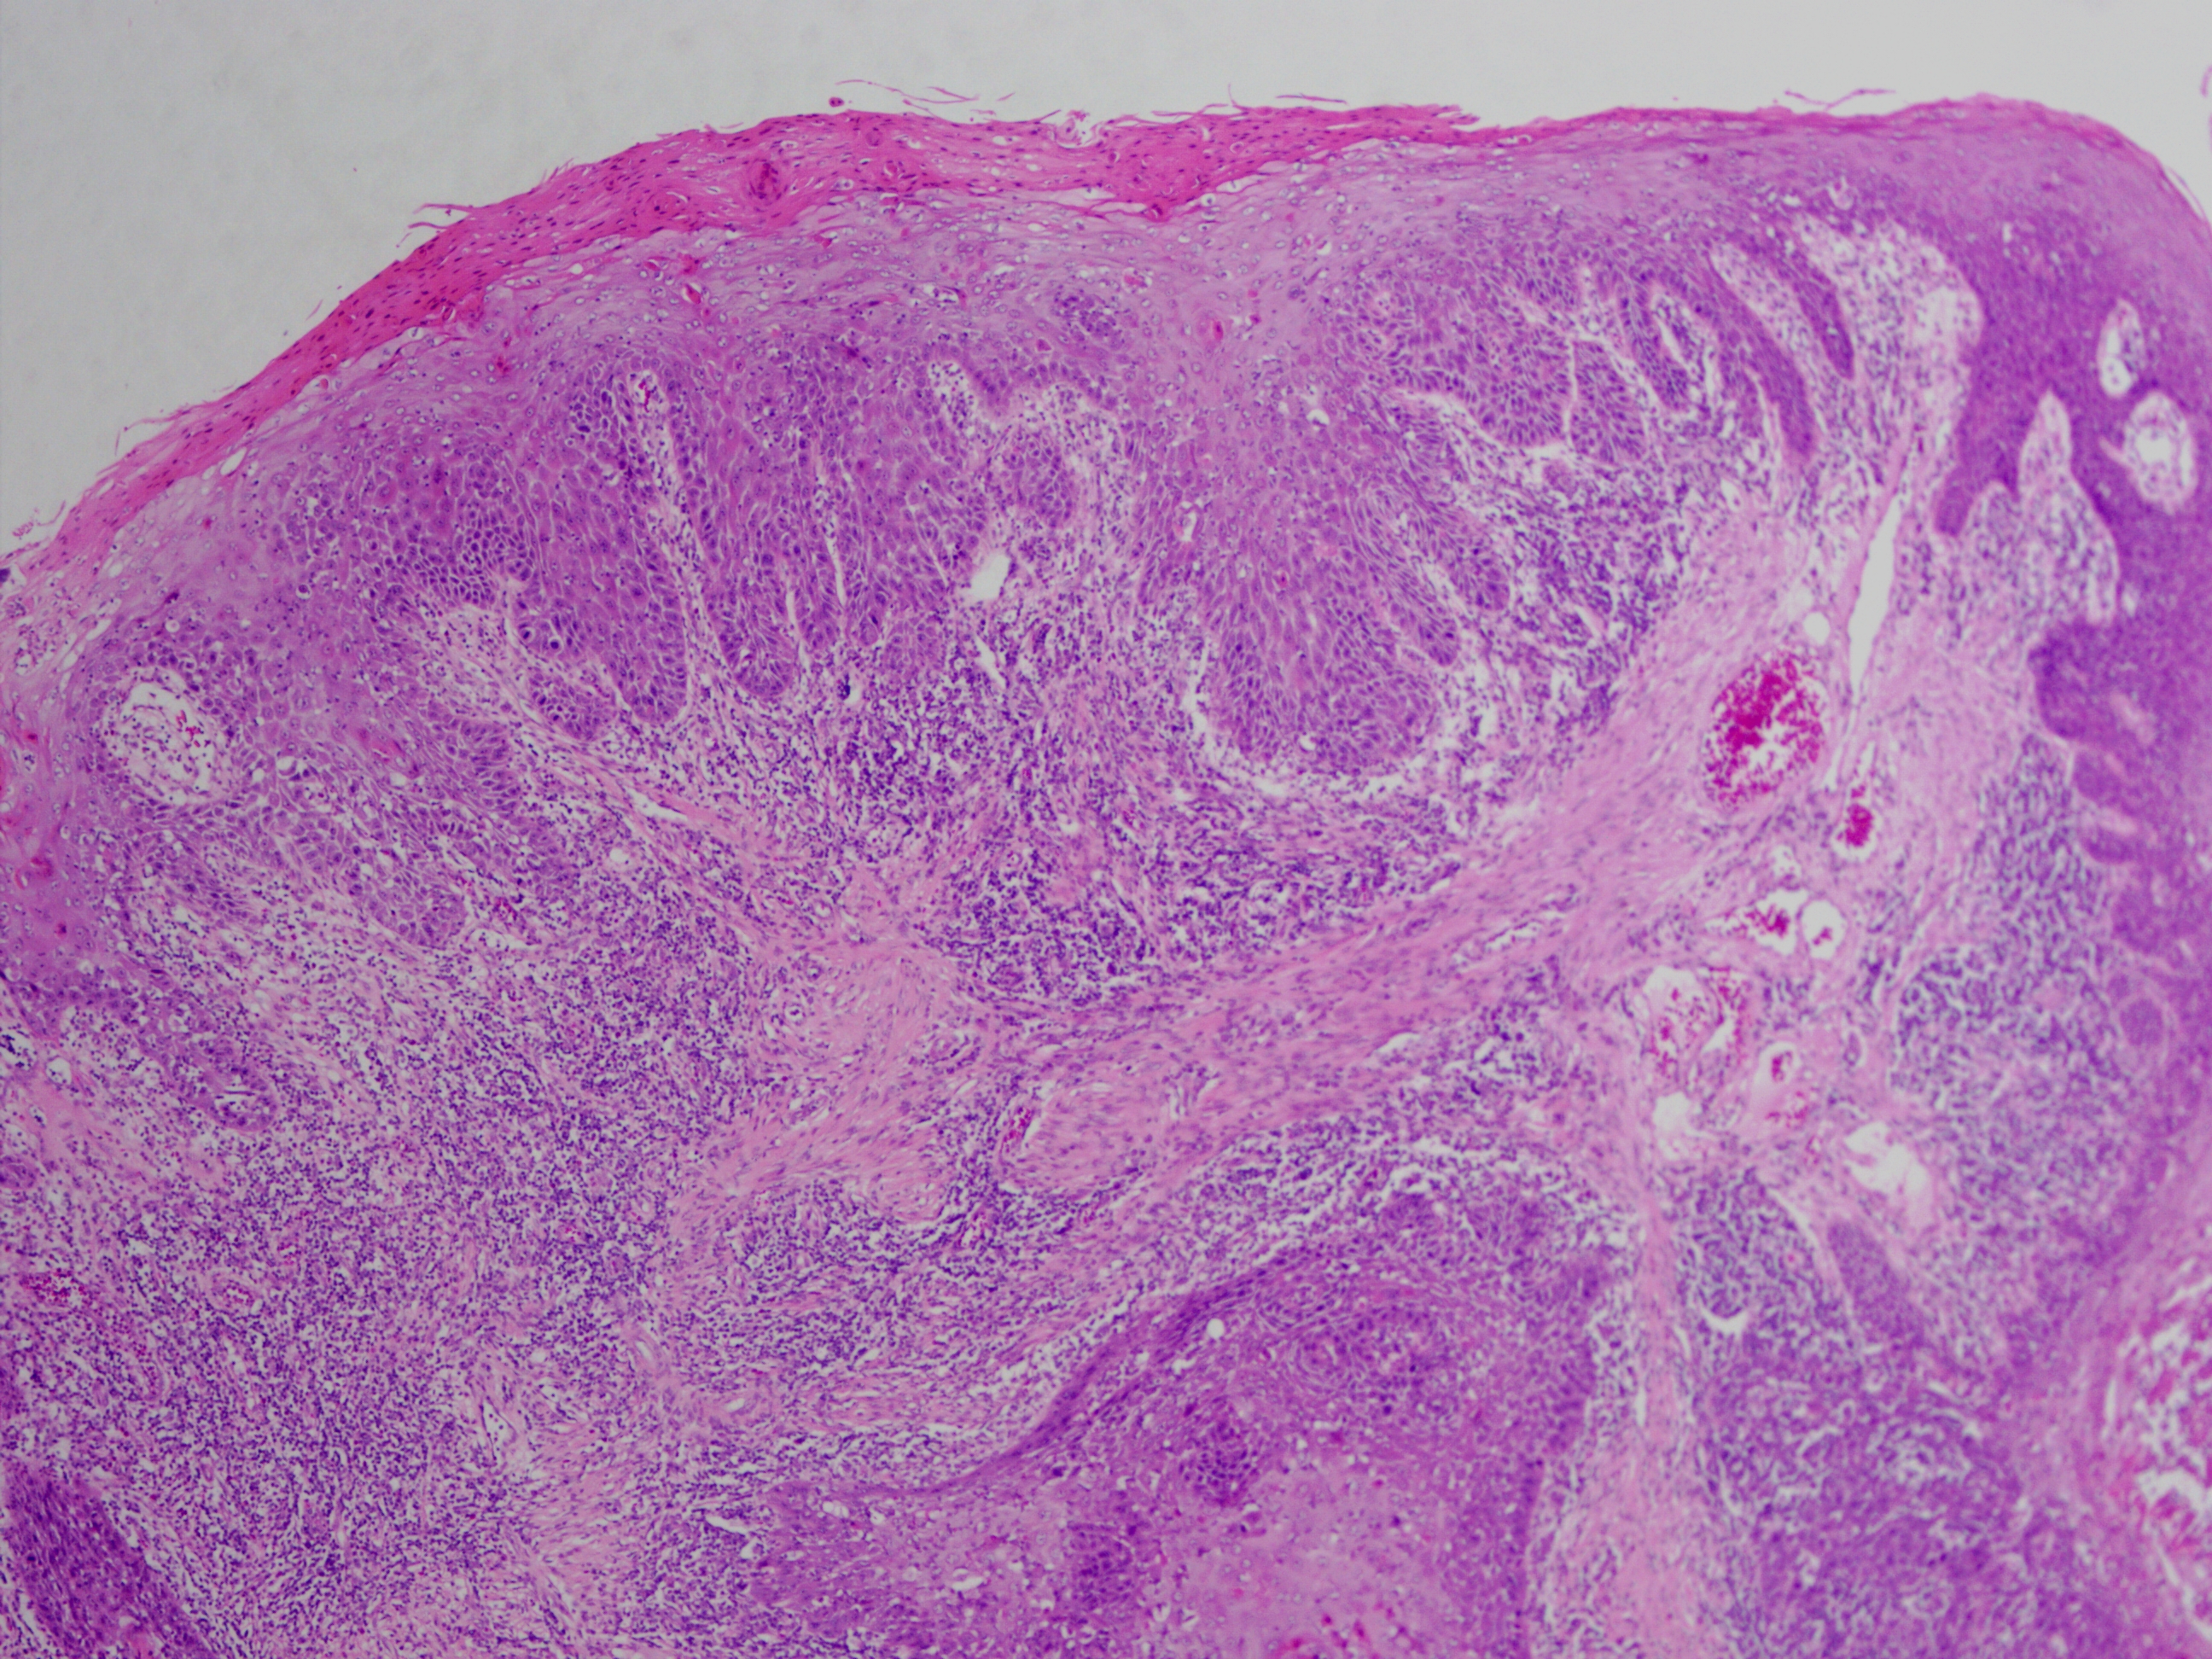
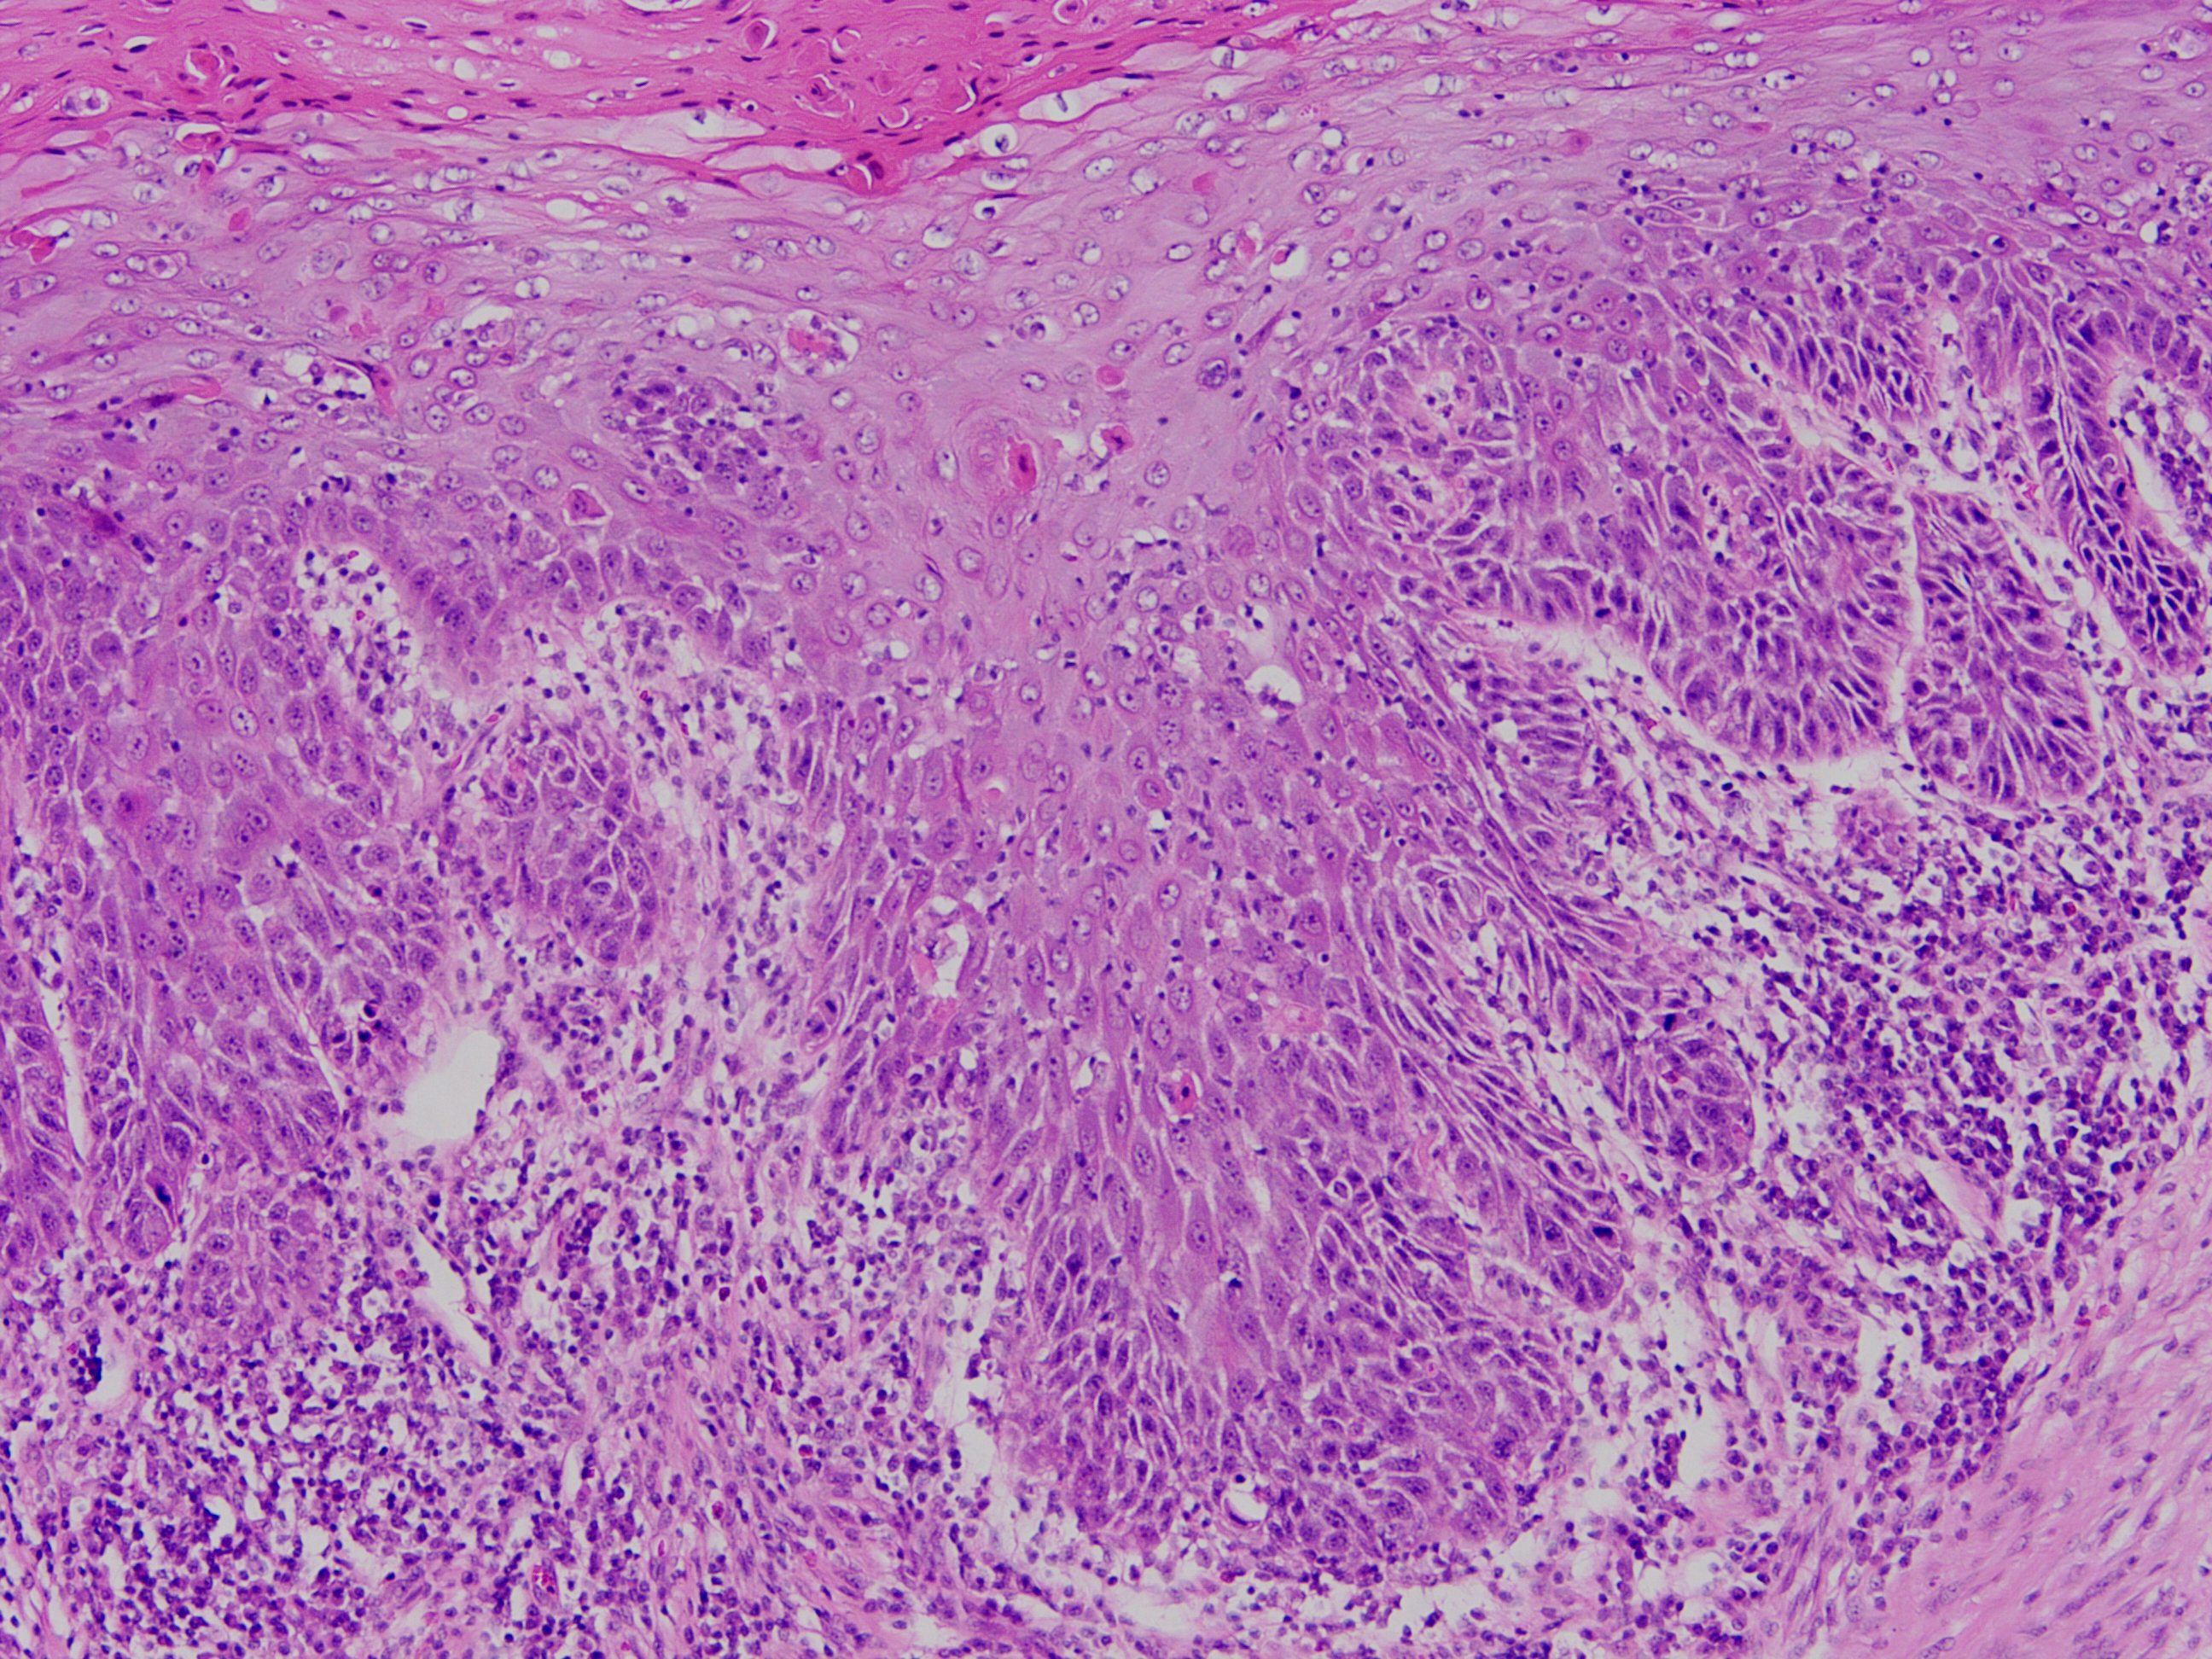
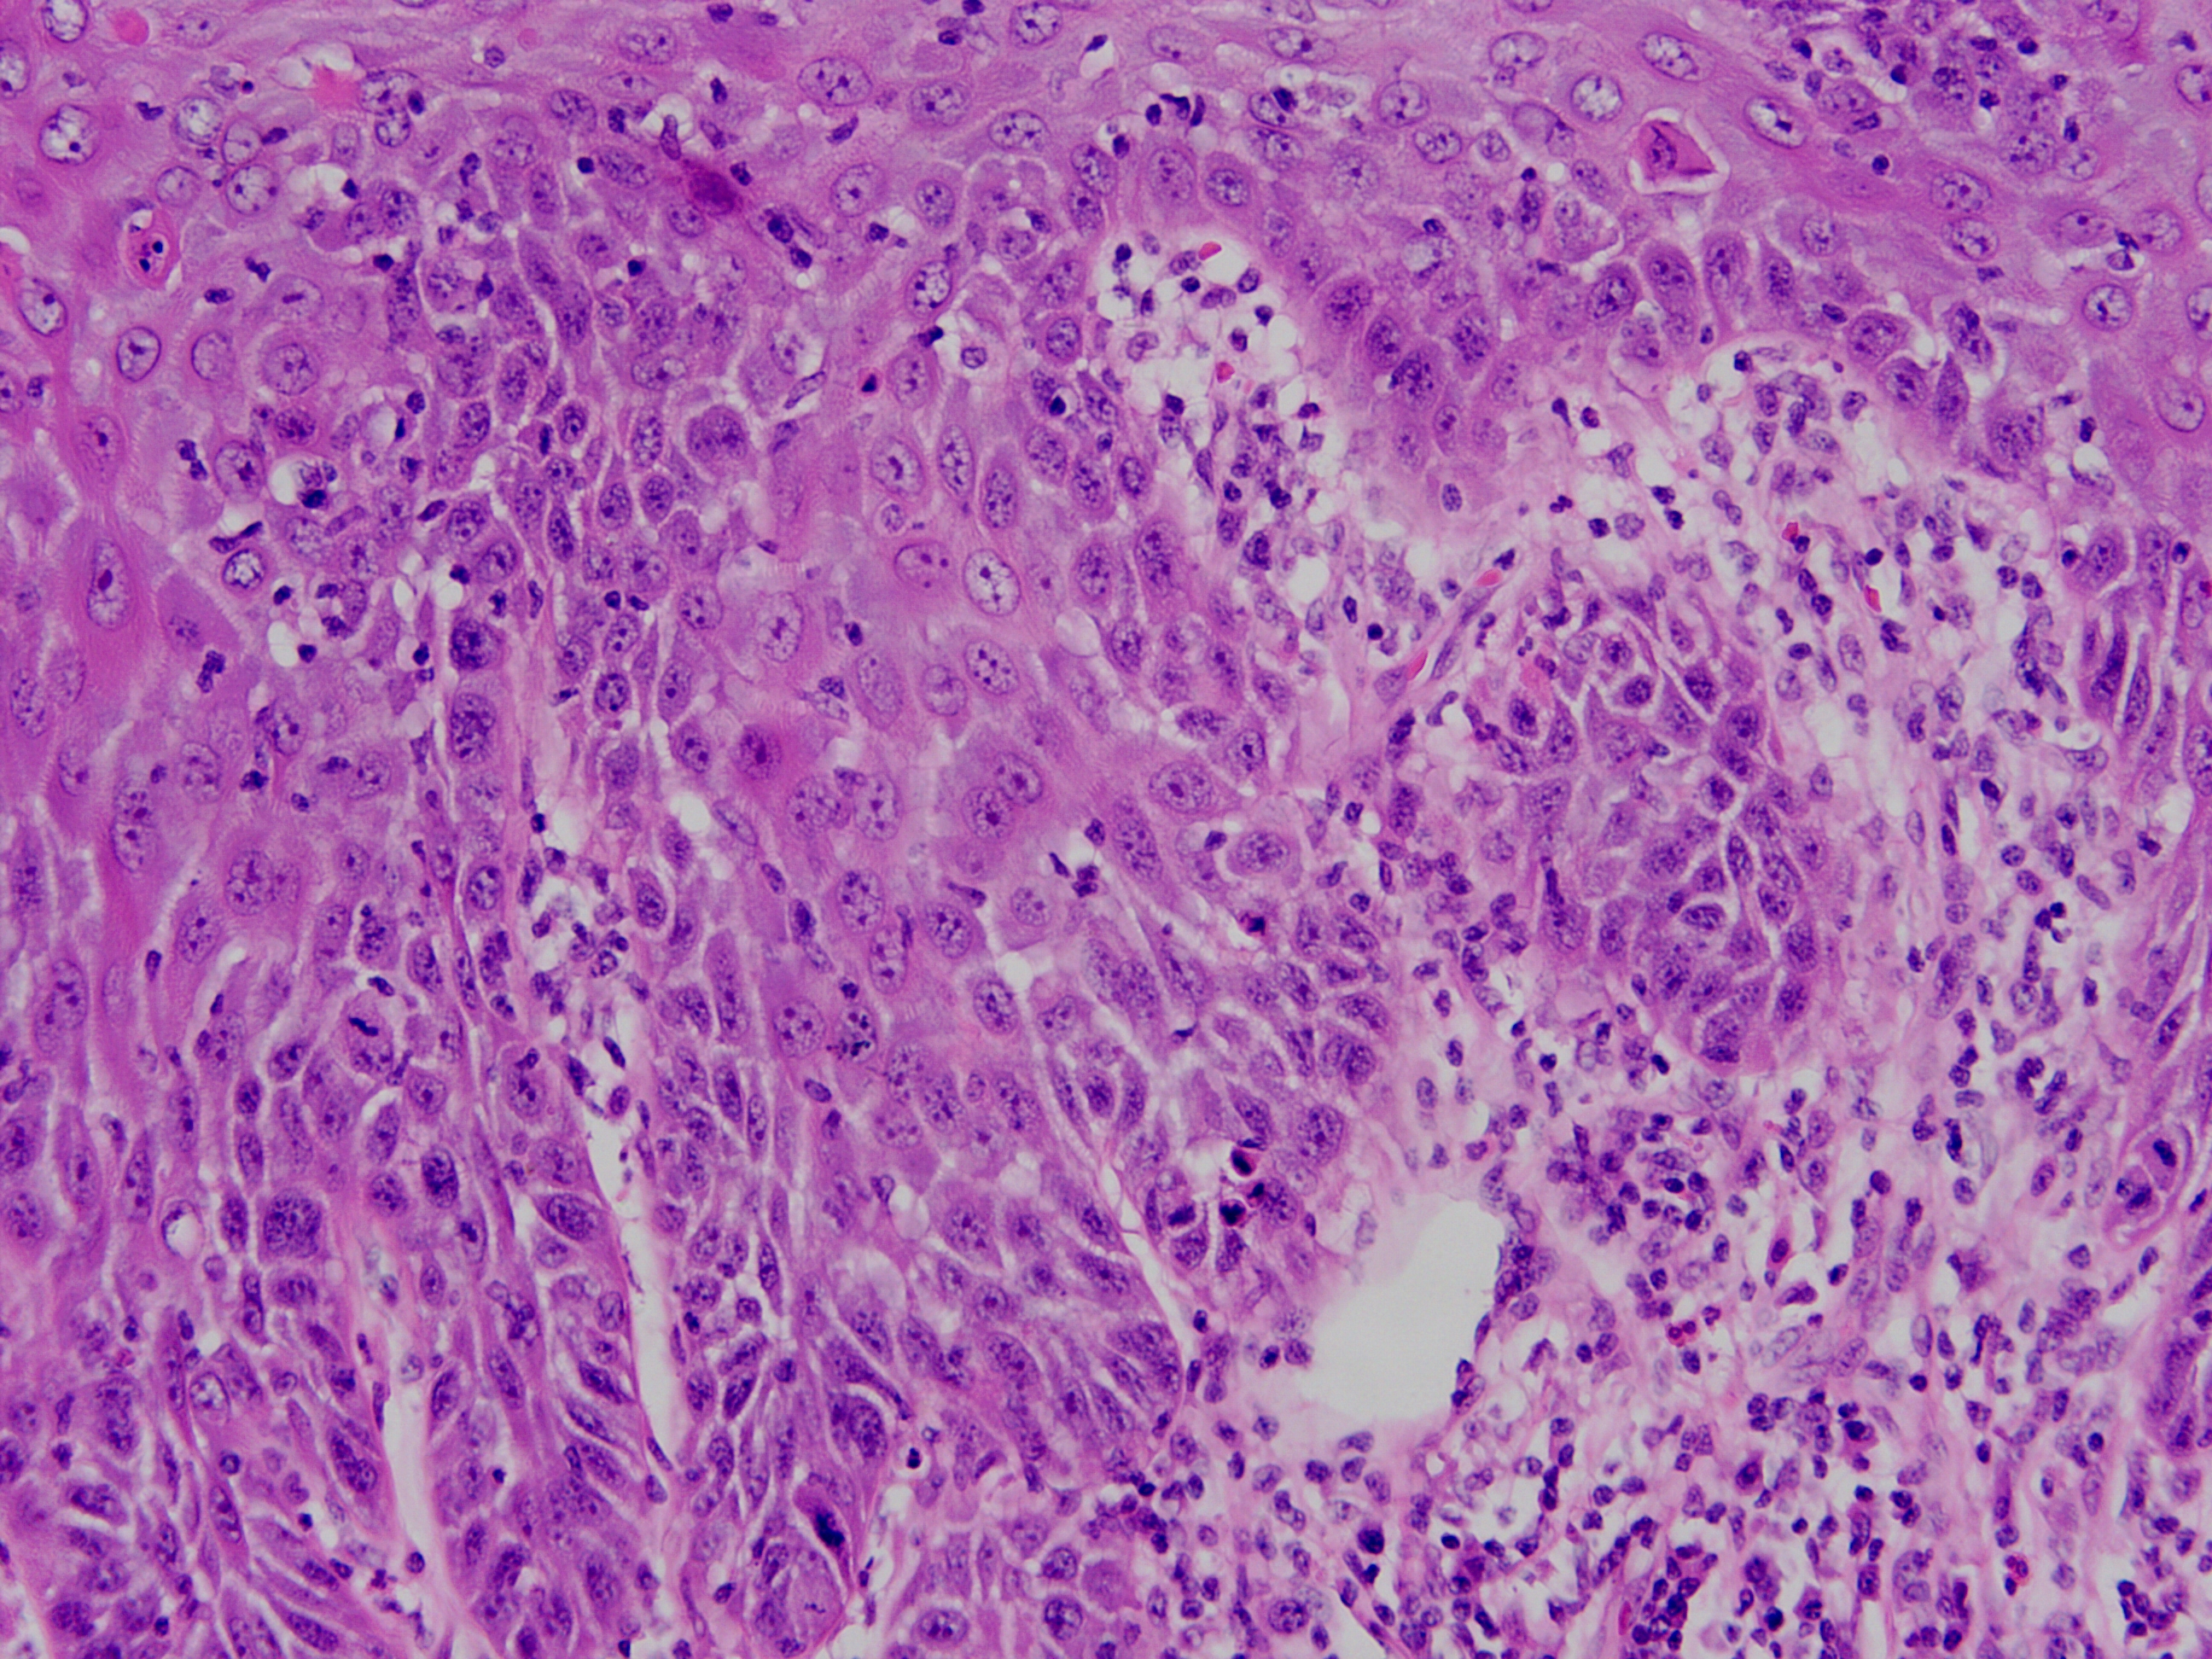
Paraffin section from the tongue, H&E: three microscope photos from the tumor at total magnifications of 40×, 100× and 200×, in that order.
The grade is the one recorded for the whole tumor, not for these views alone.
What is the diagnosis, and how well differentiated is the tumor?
Squamous cell carcinoma (SCC), moderately differentiated.